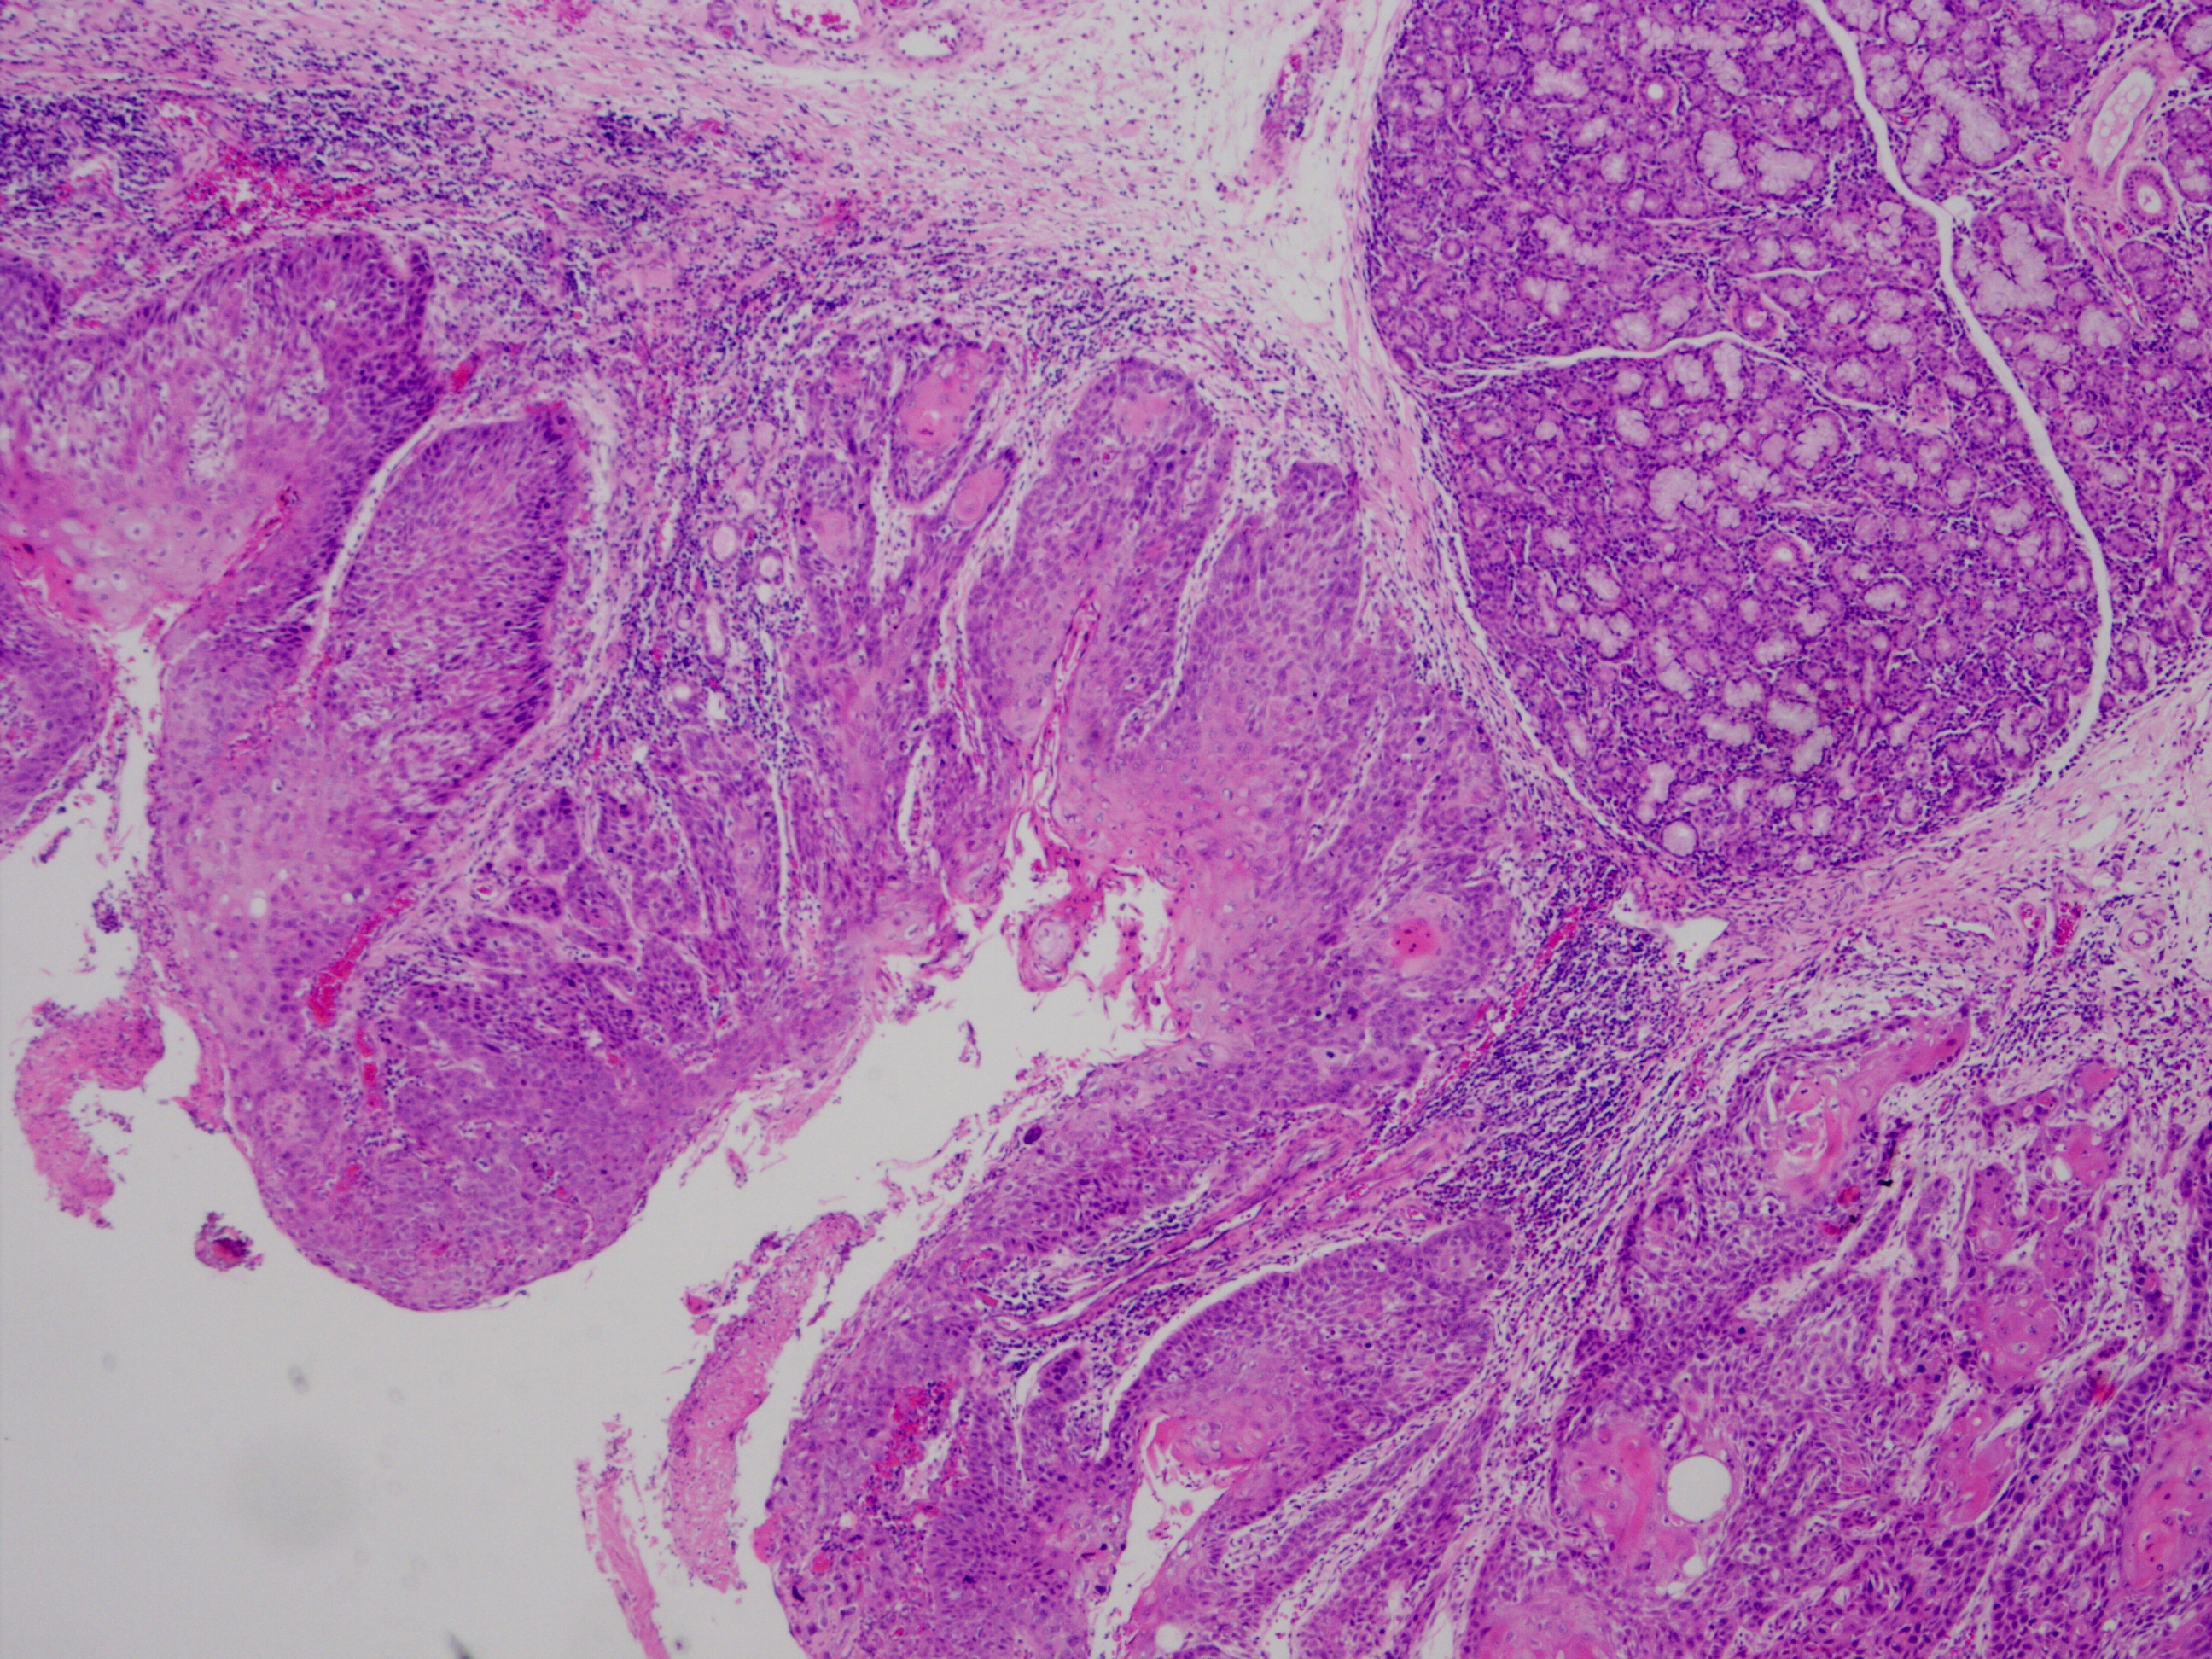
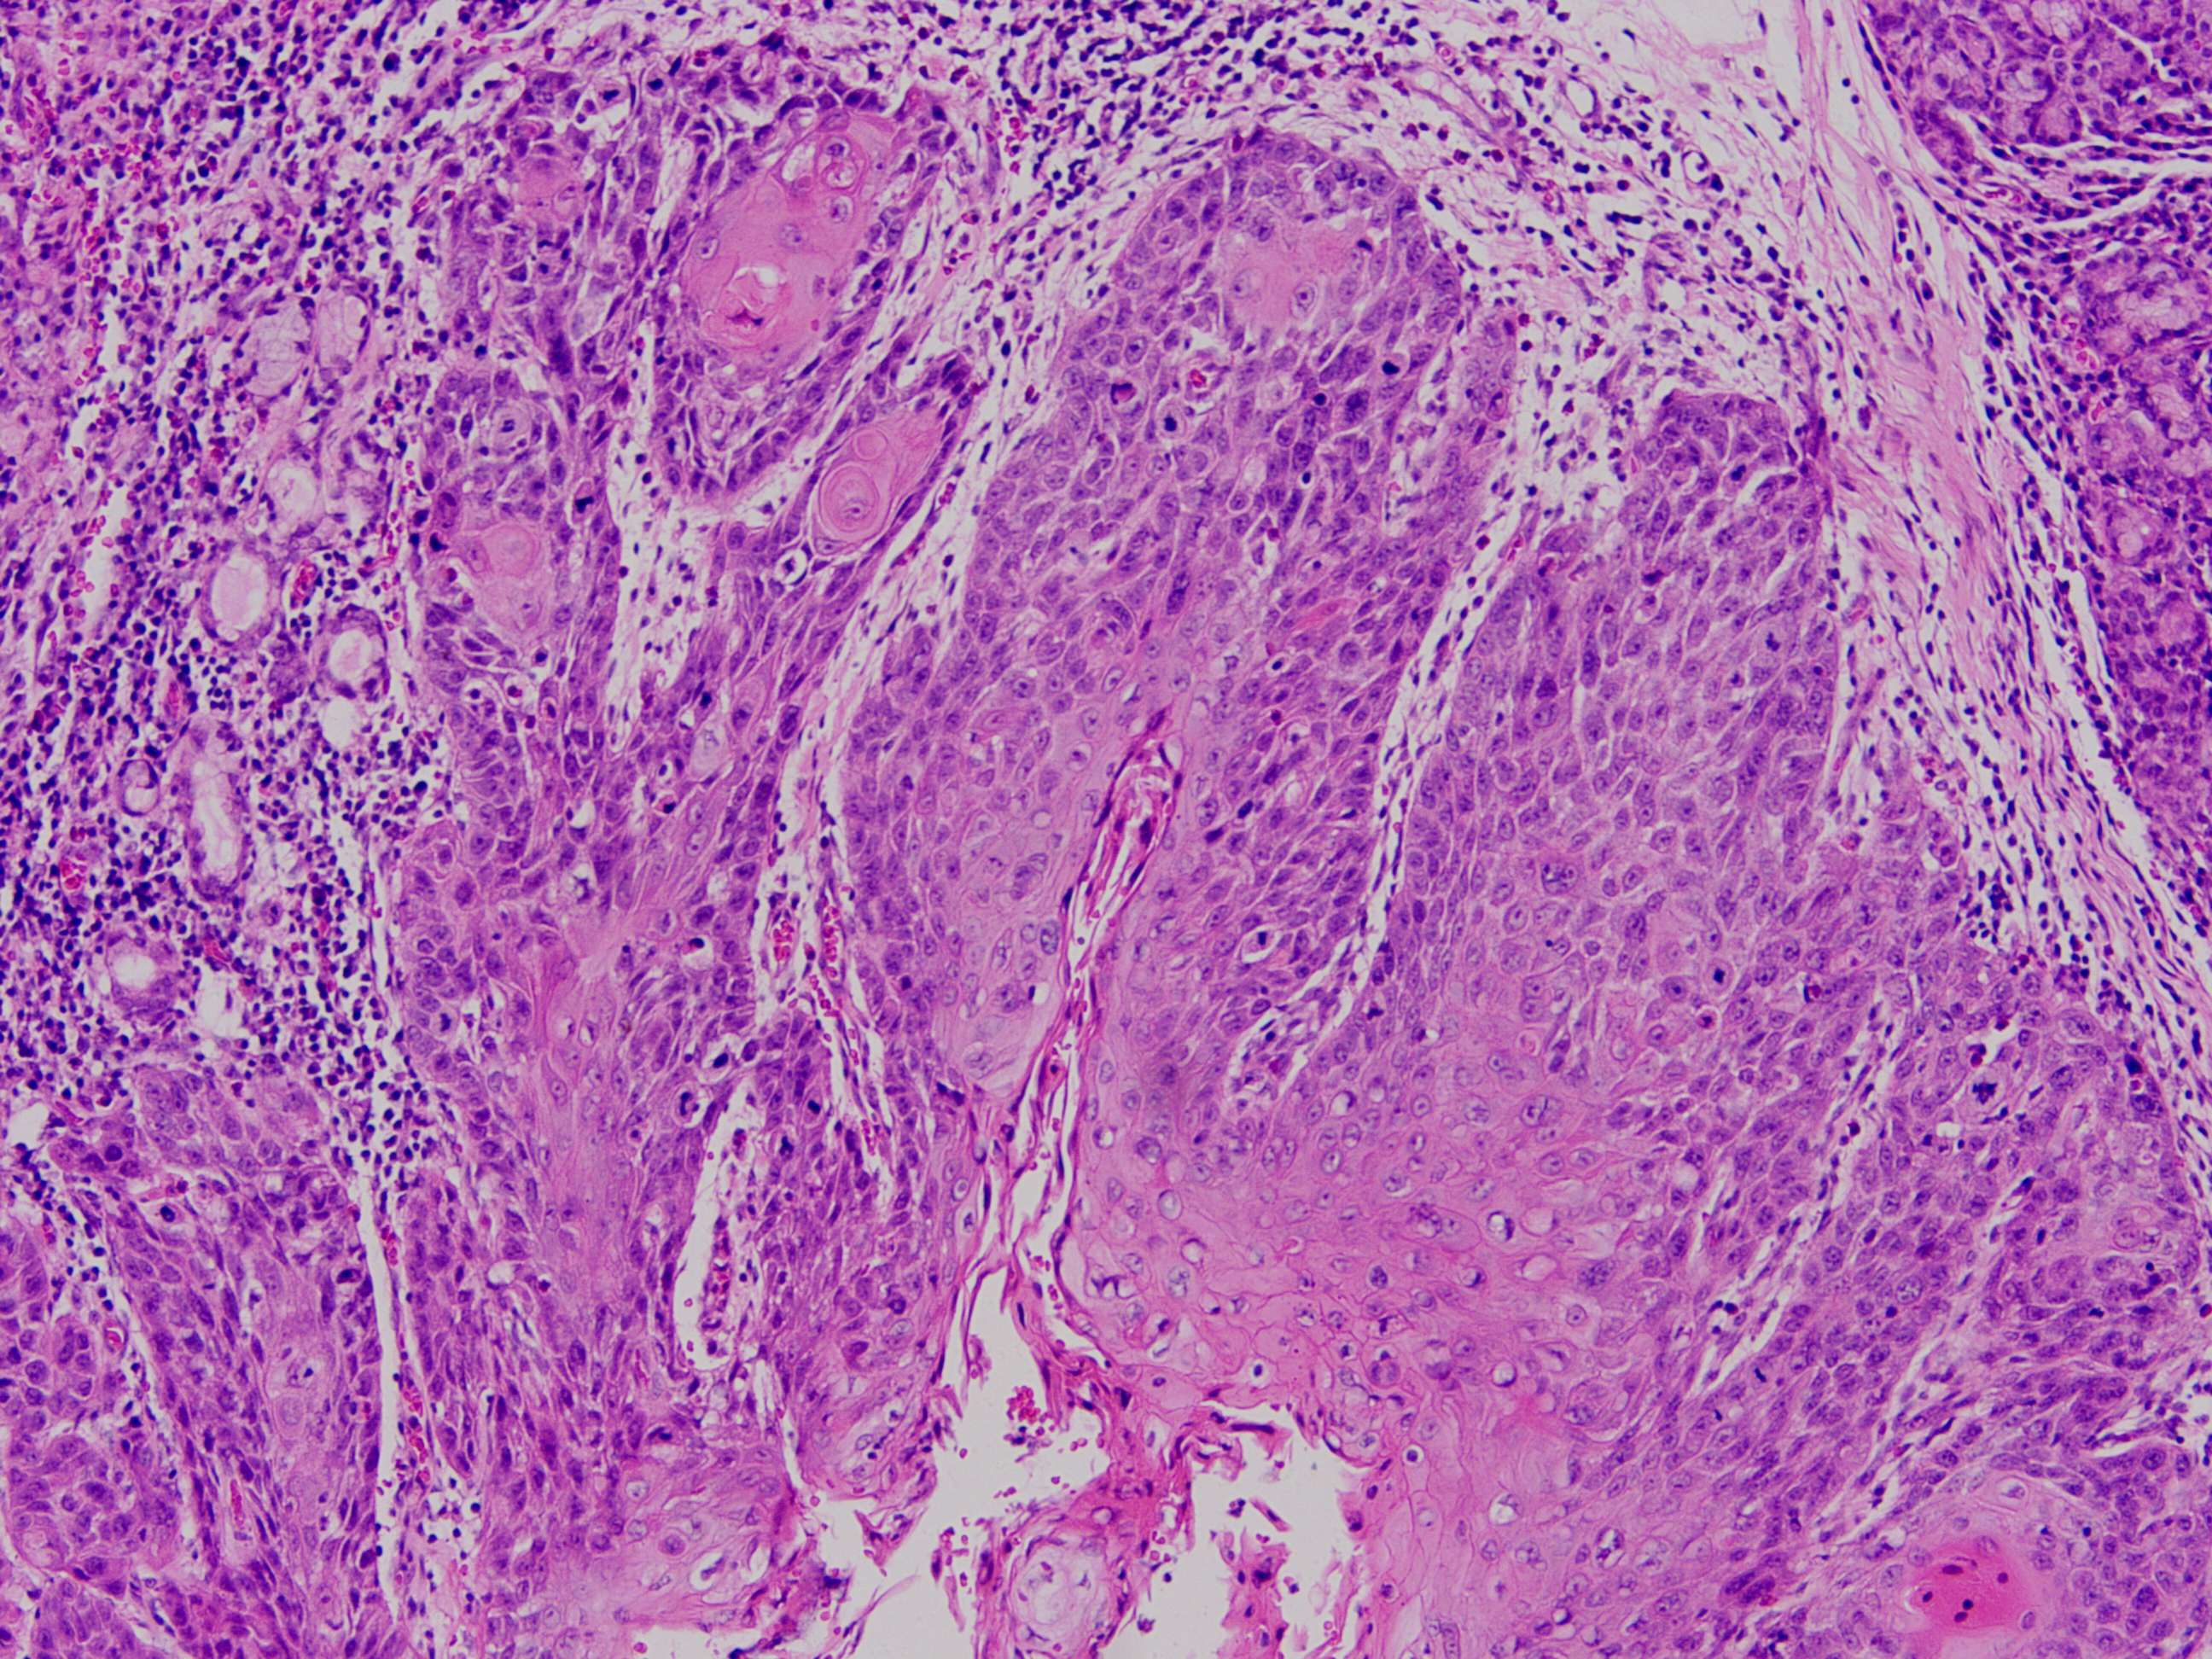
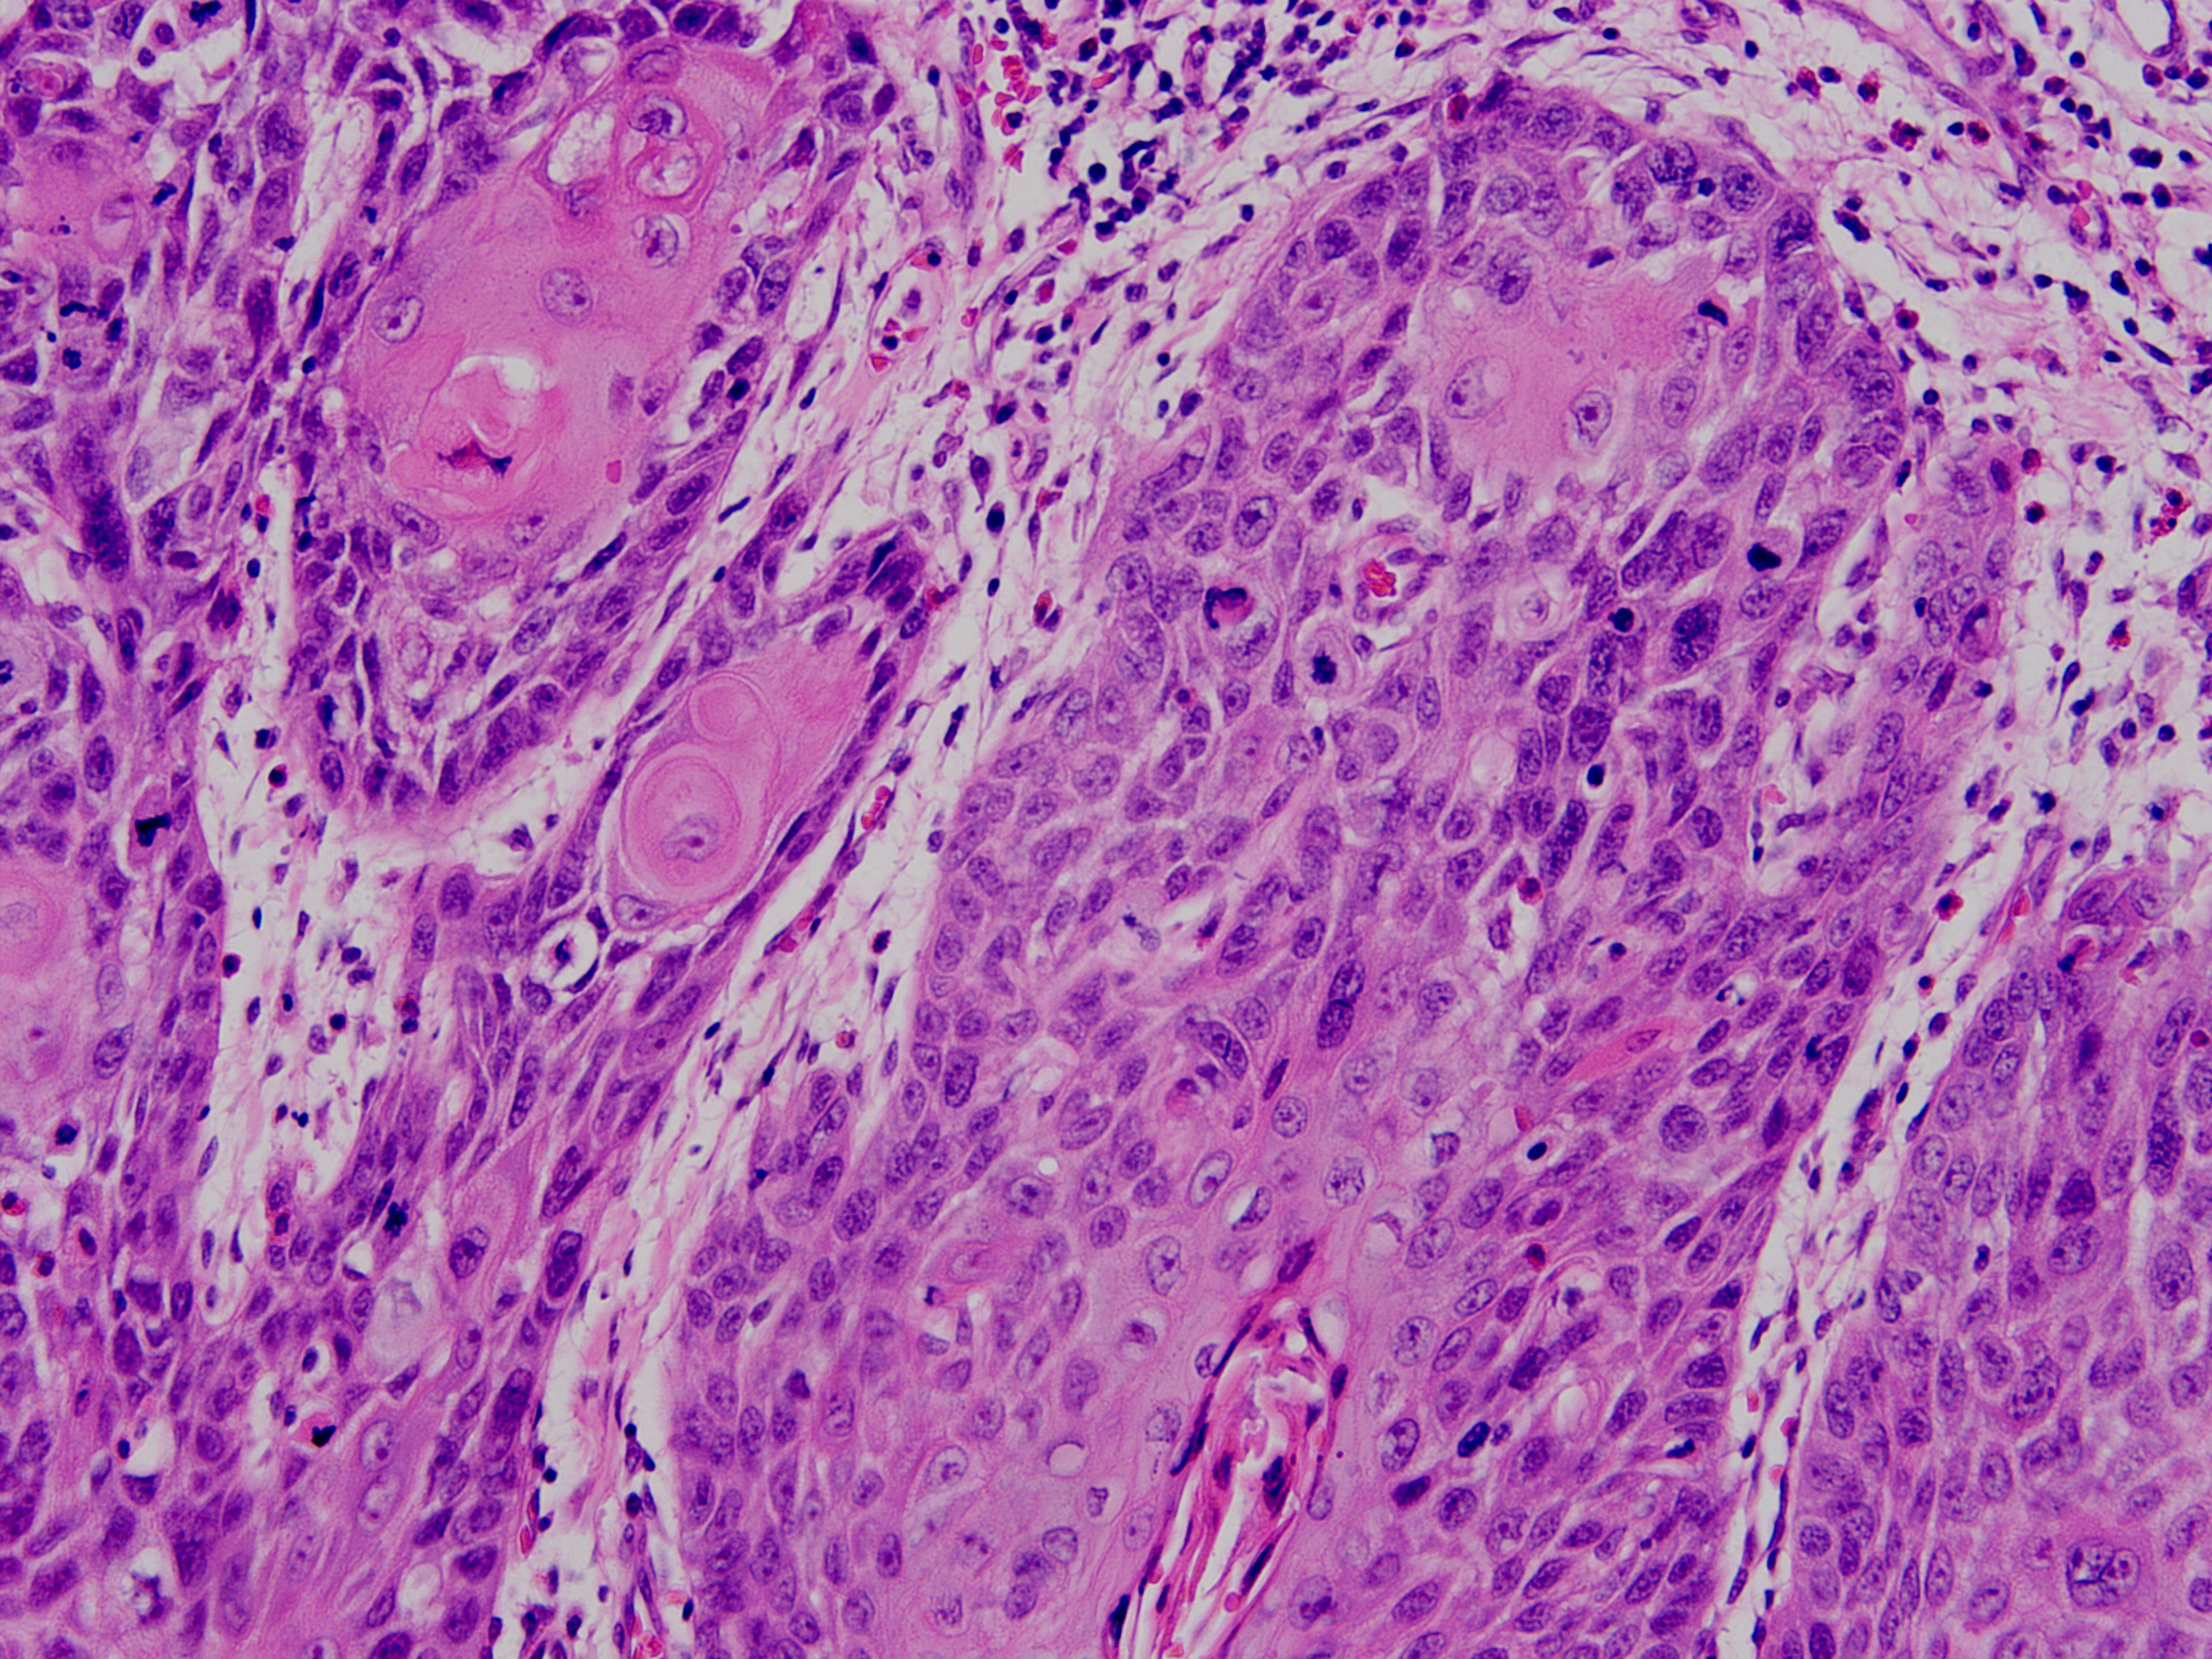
Three microscope photos with objectives of 4×, 10× and 20×, in that order: a lesion removed from the floor of the mouth, stained with H&E, showing the tumor core.
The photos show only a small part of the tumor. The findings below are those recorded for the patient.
Diagnosis: squamous cell carcinoma
Tumor differentiation: well differentiated
Perineural invasion: not recorded
Intravascular tumor emboli: not recorded
Lymph node metastasis: not recorded
Surgical margin: negative